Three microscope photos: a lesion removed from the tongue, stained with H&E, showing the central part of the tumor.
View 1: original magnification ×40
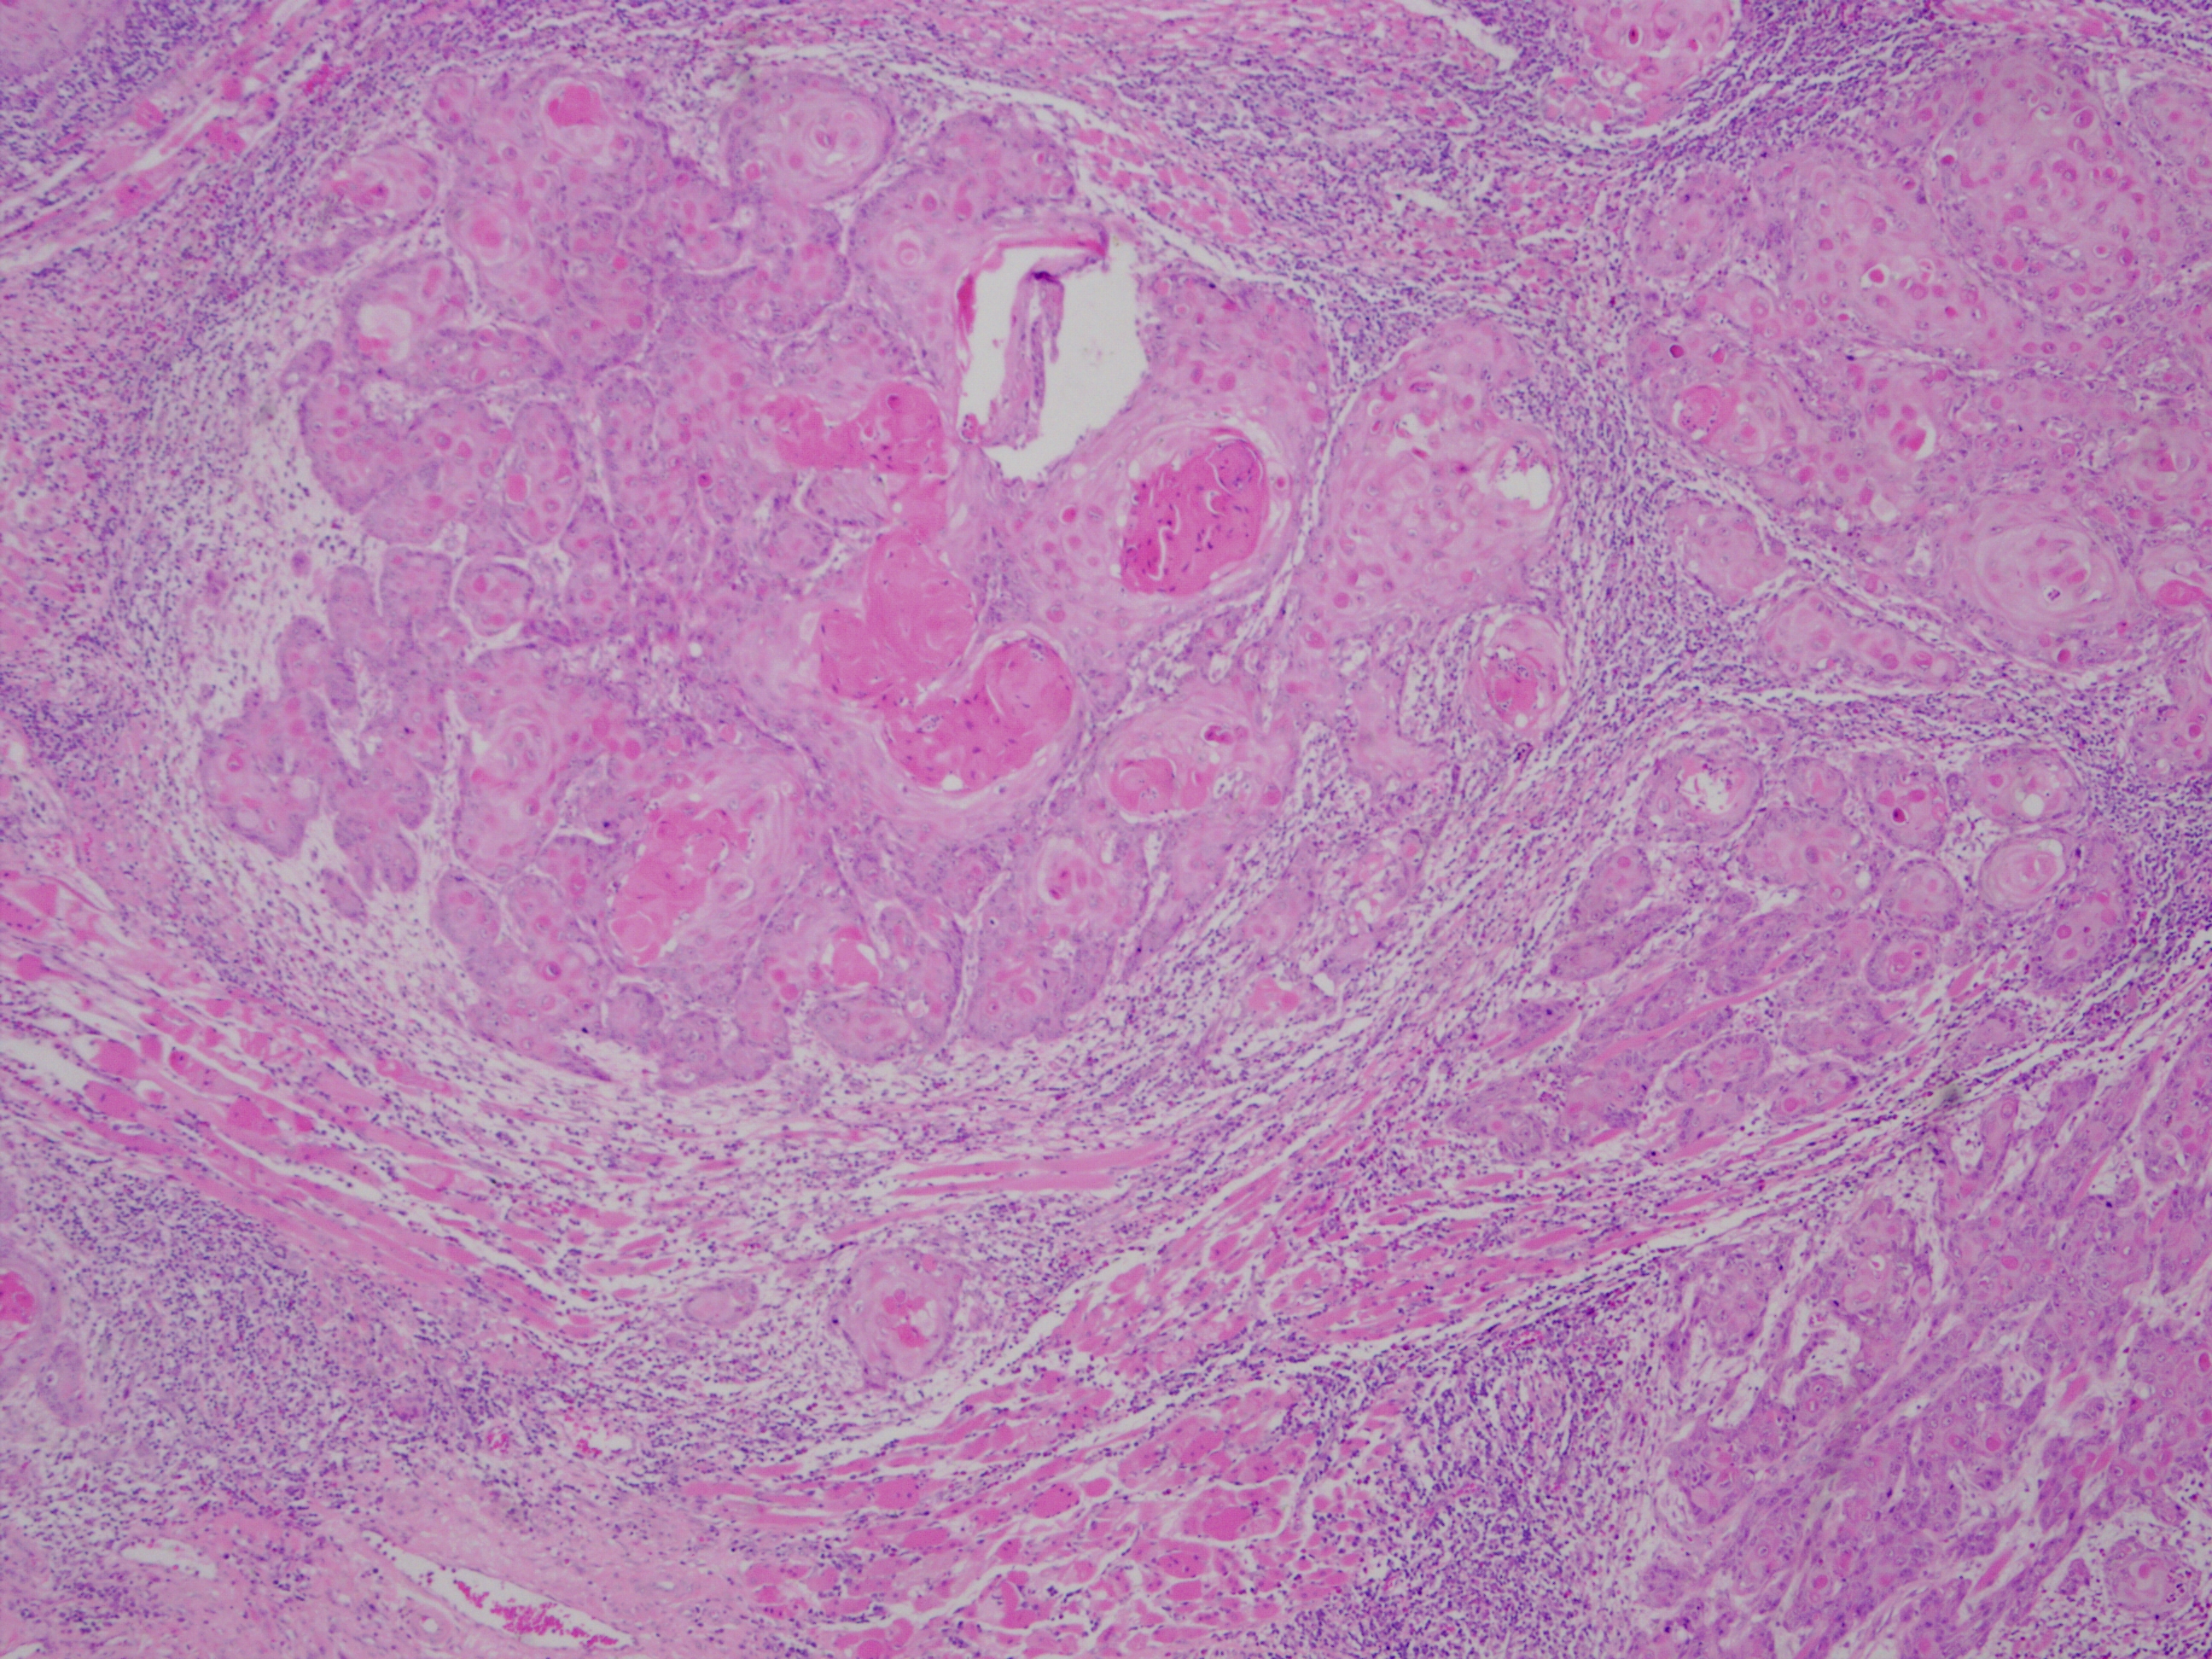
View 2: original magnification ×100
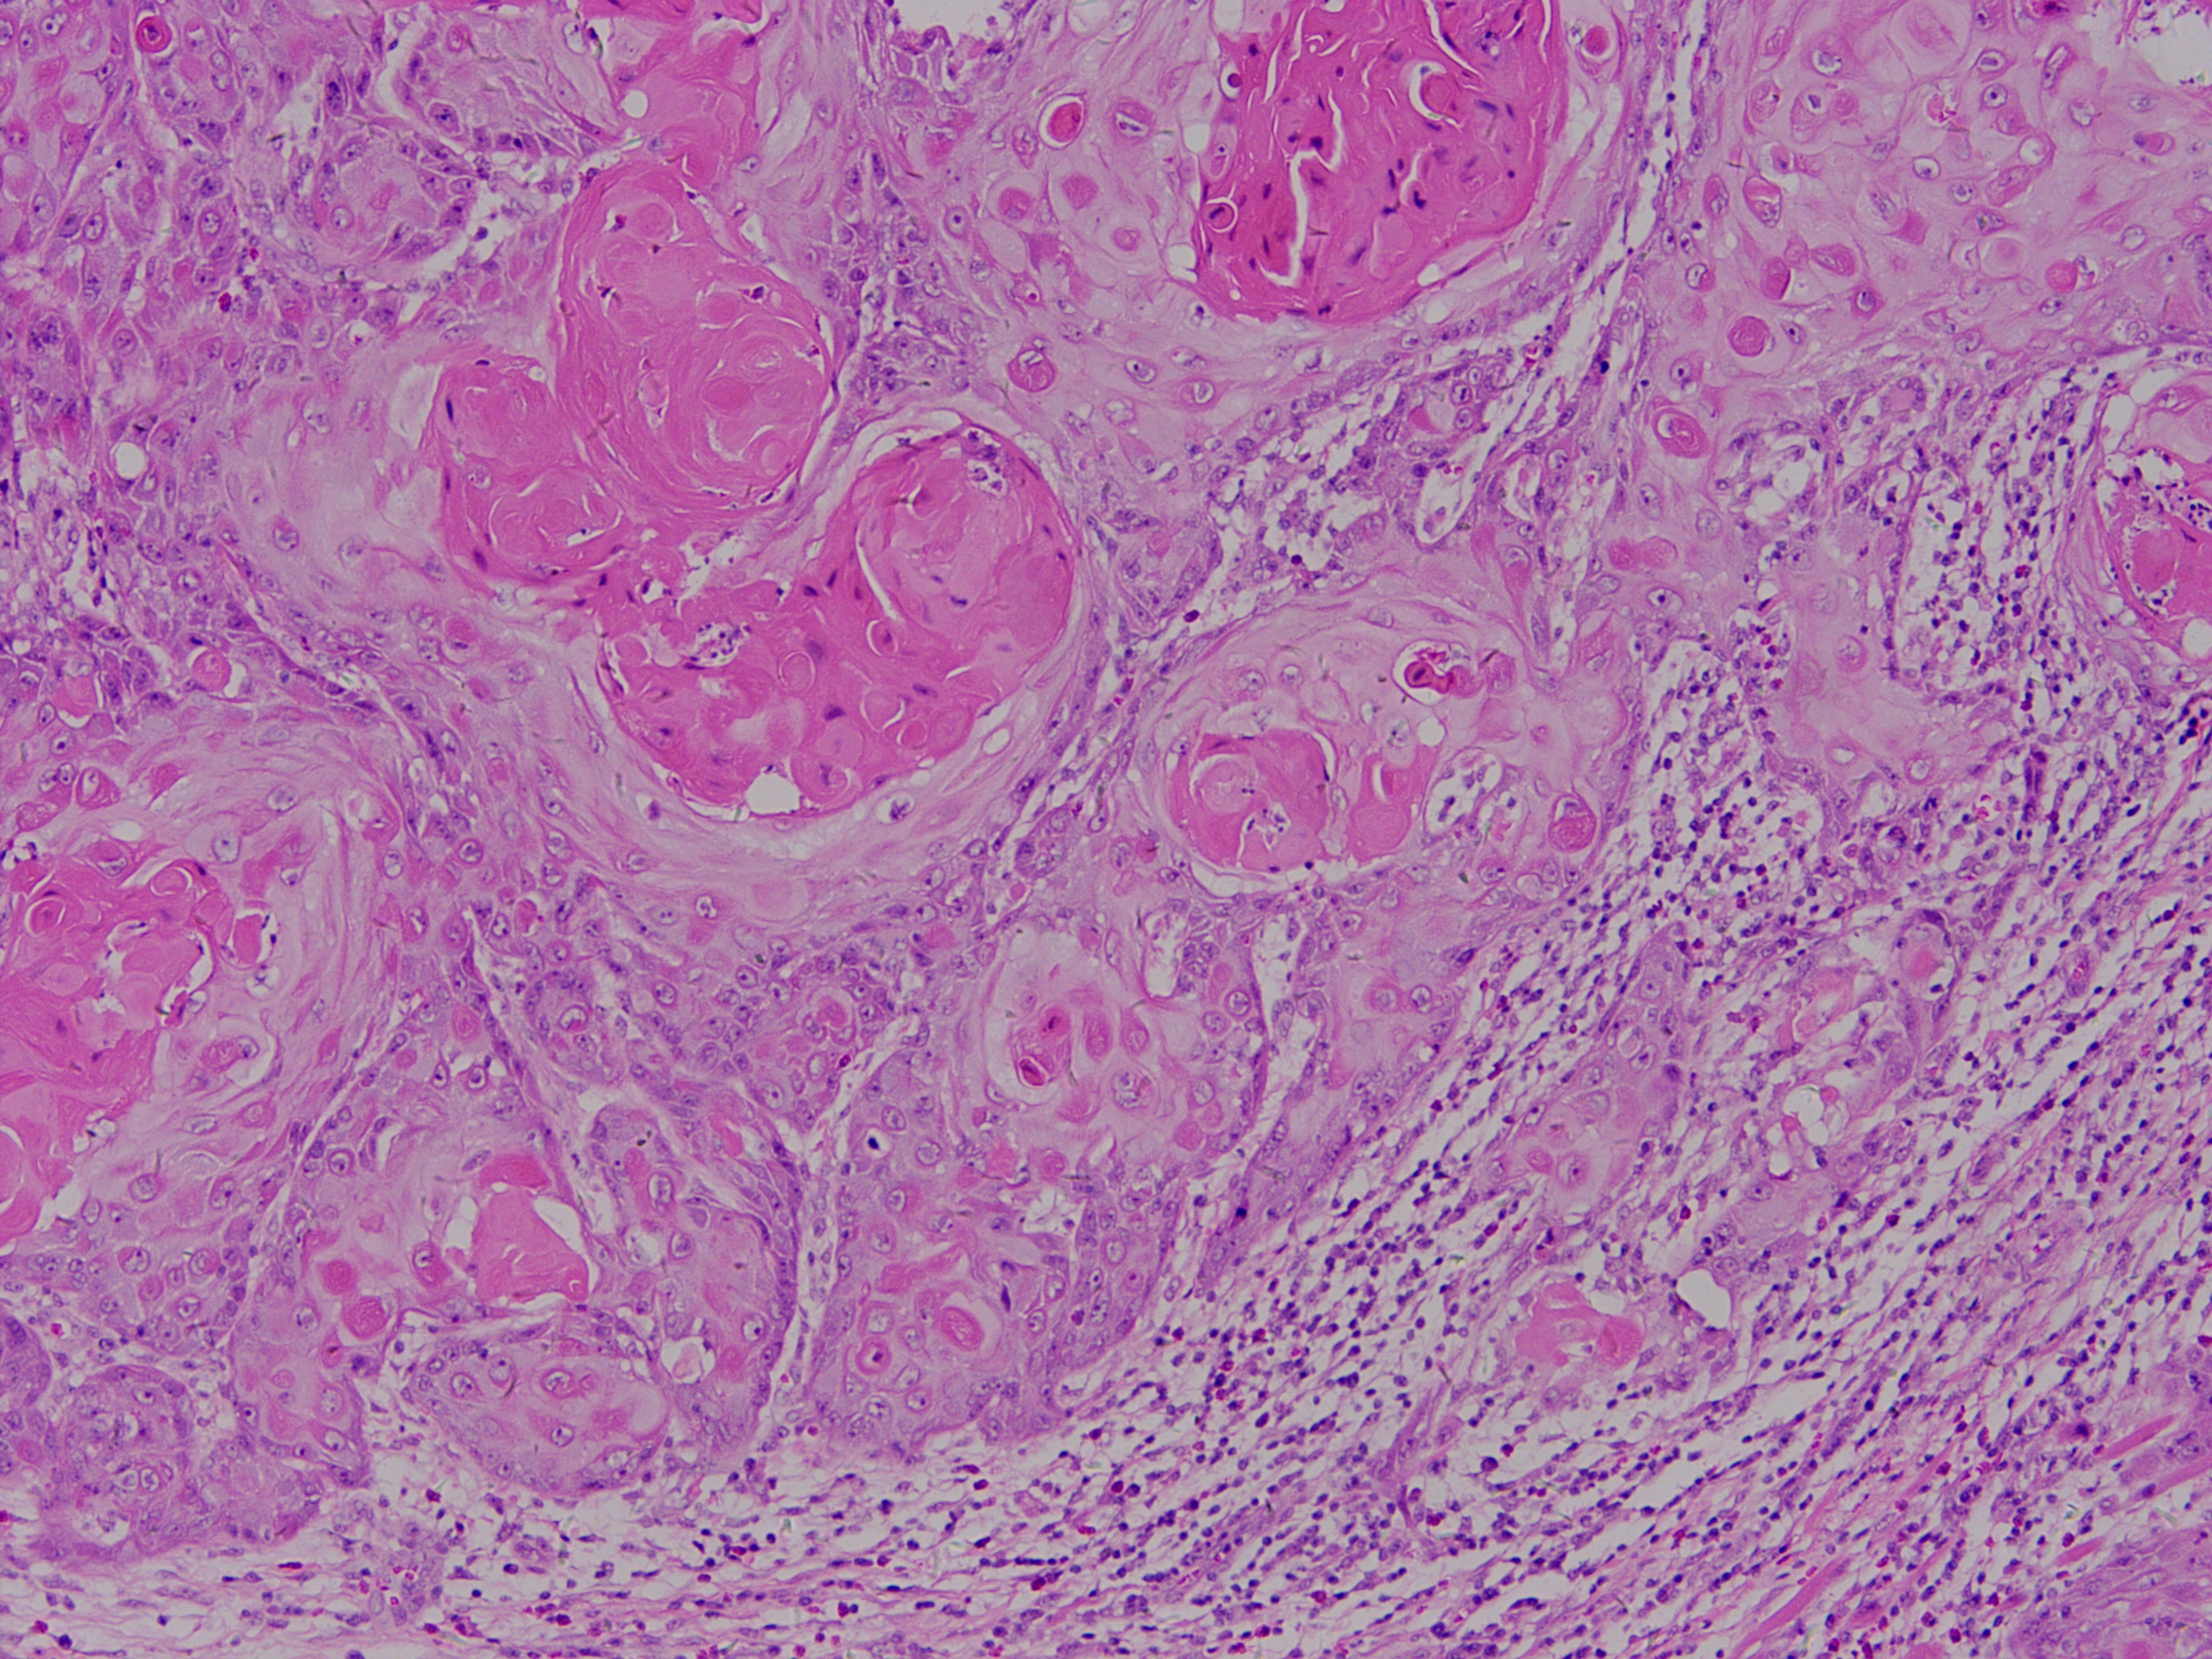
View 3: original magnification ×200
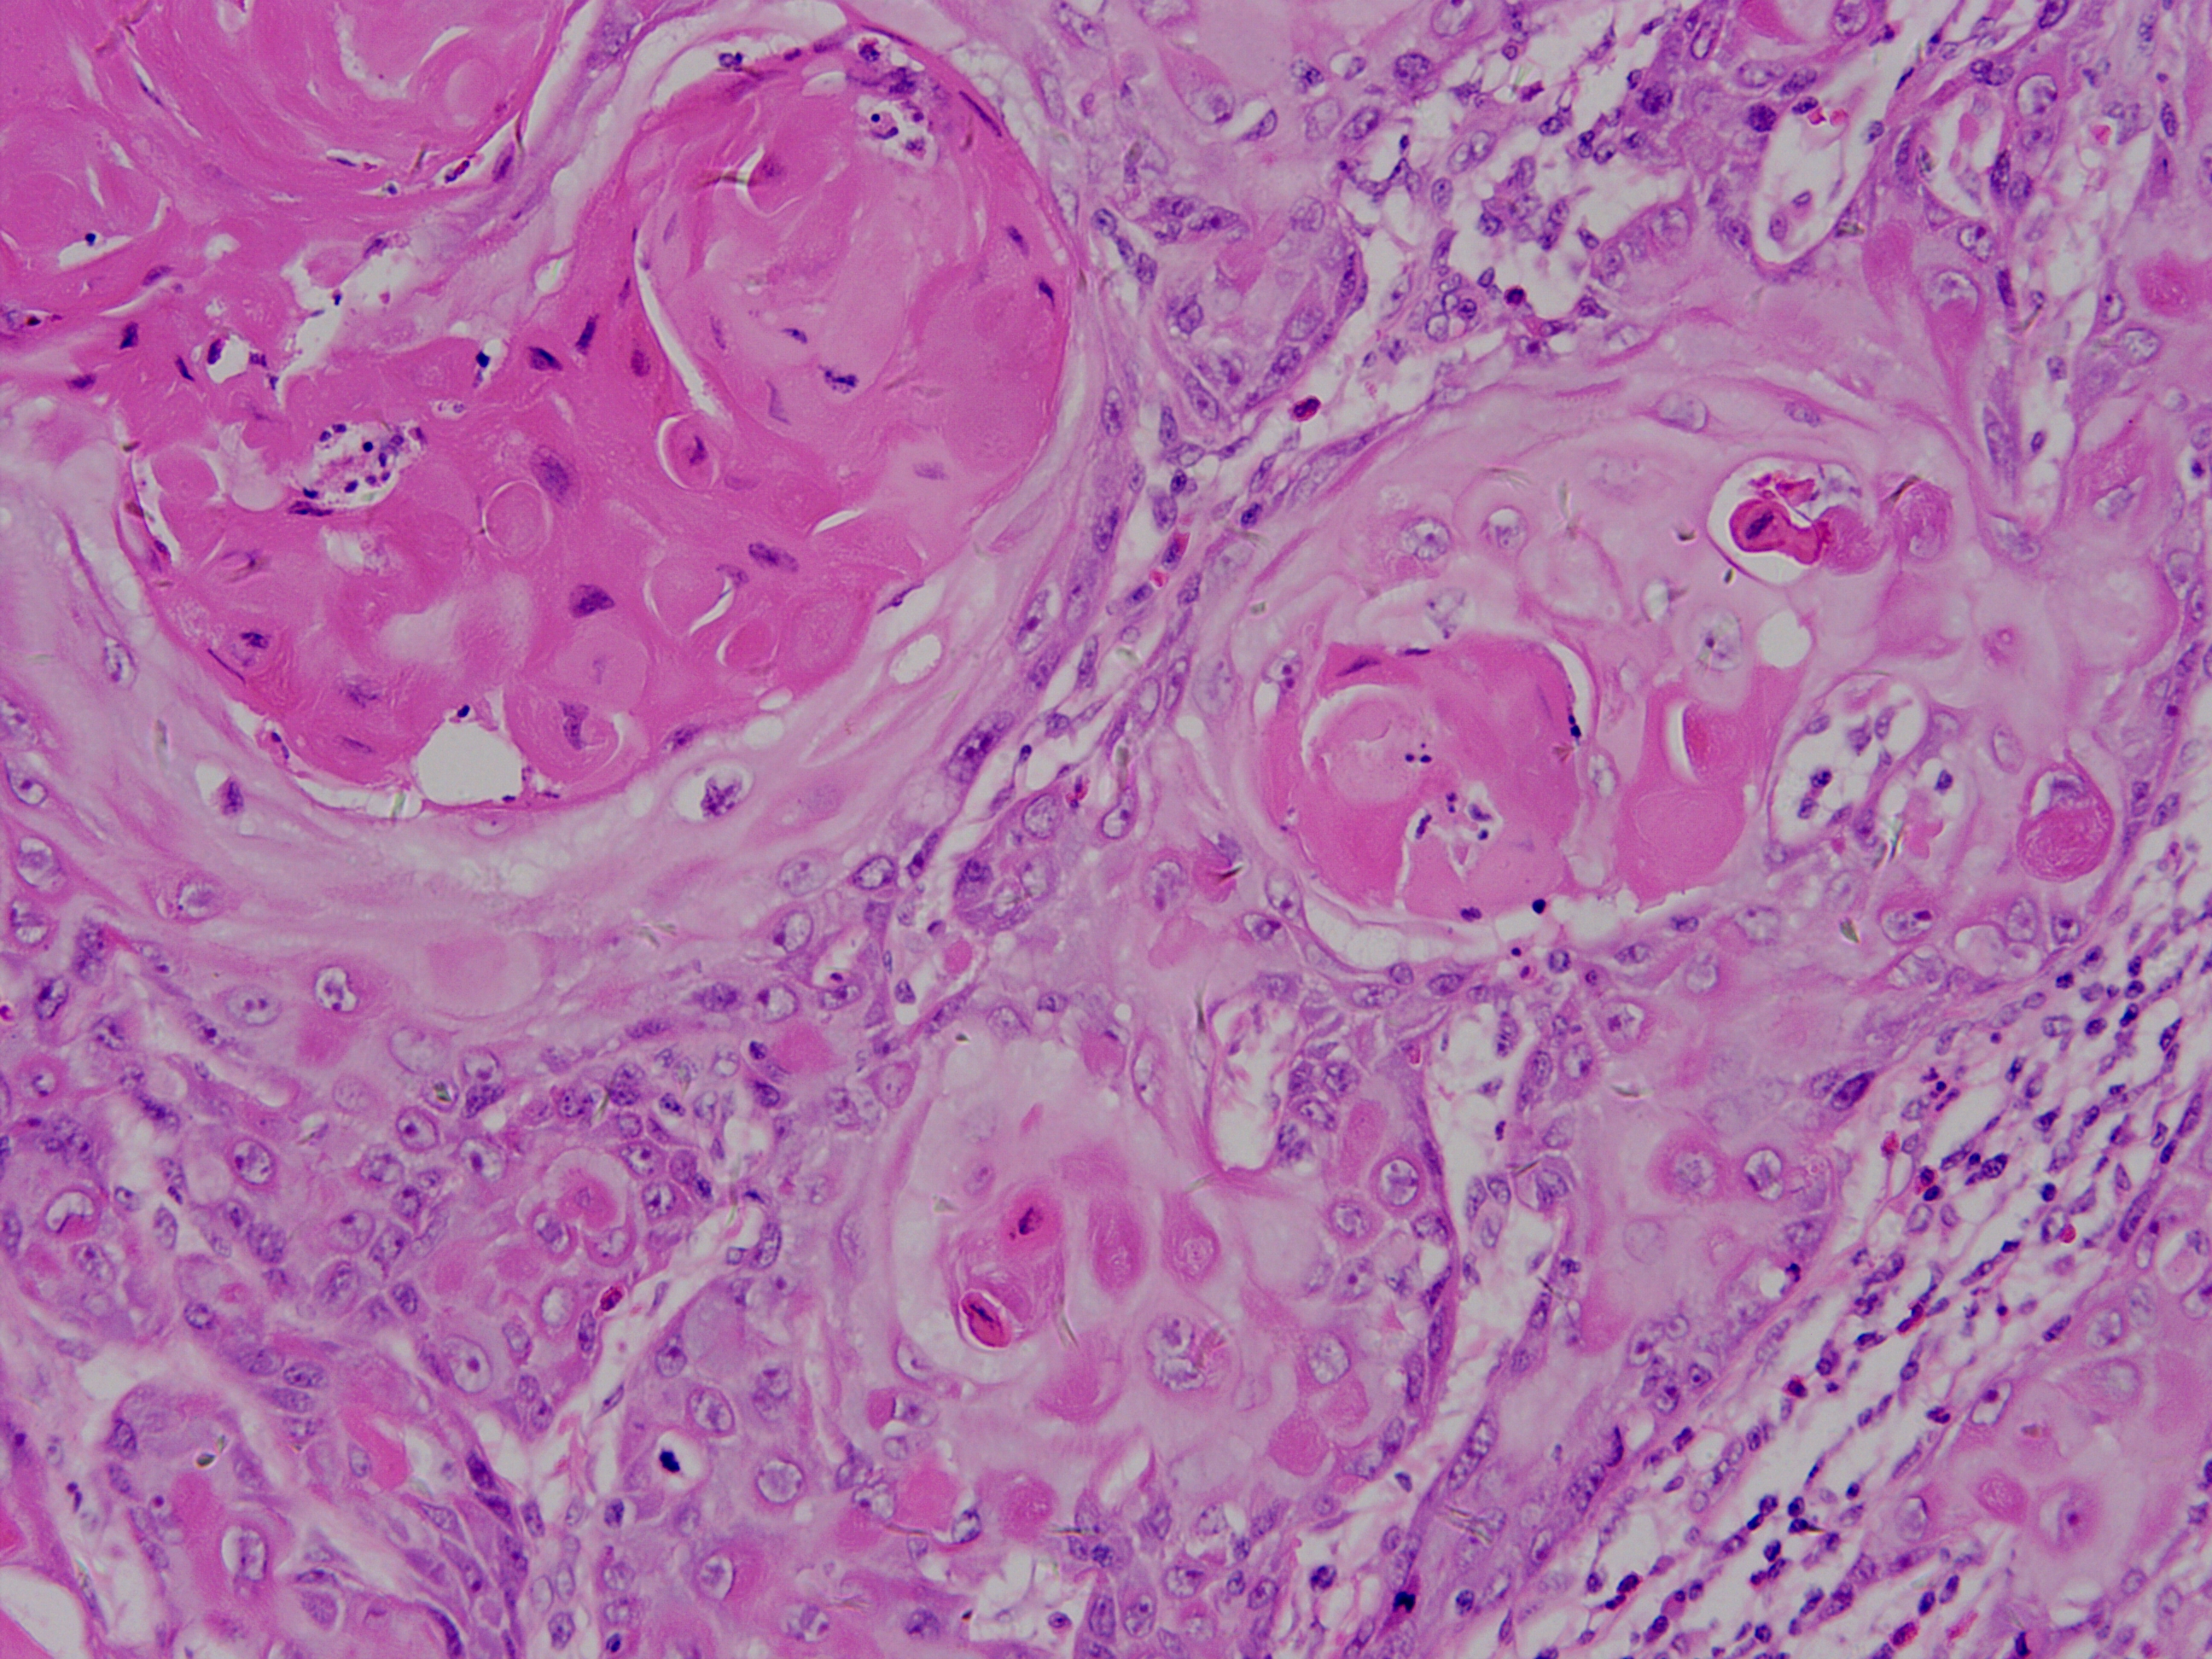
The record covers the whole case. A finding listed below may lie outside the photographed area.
The diagnosis is squamous cell carcinoma, well differentiated. There is no record of vascular invasion, perineural invasion or lymph node metastasis. The surgical margin was recorded as clear of tumor.